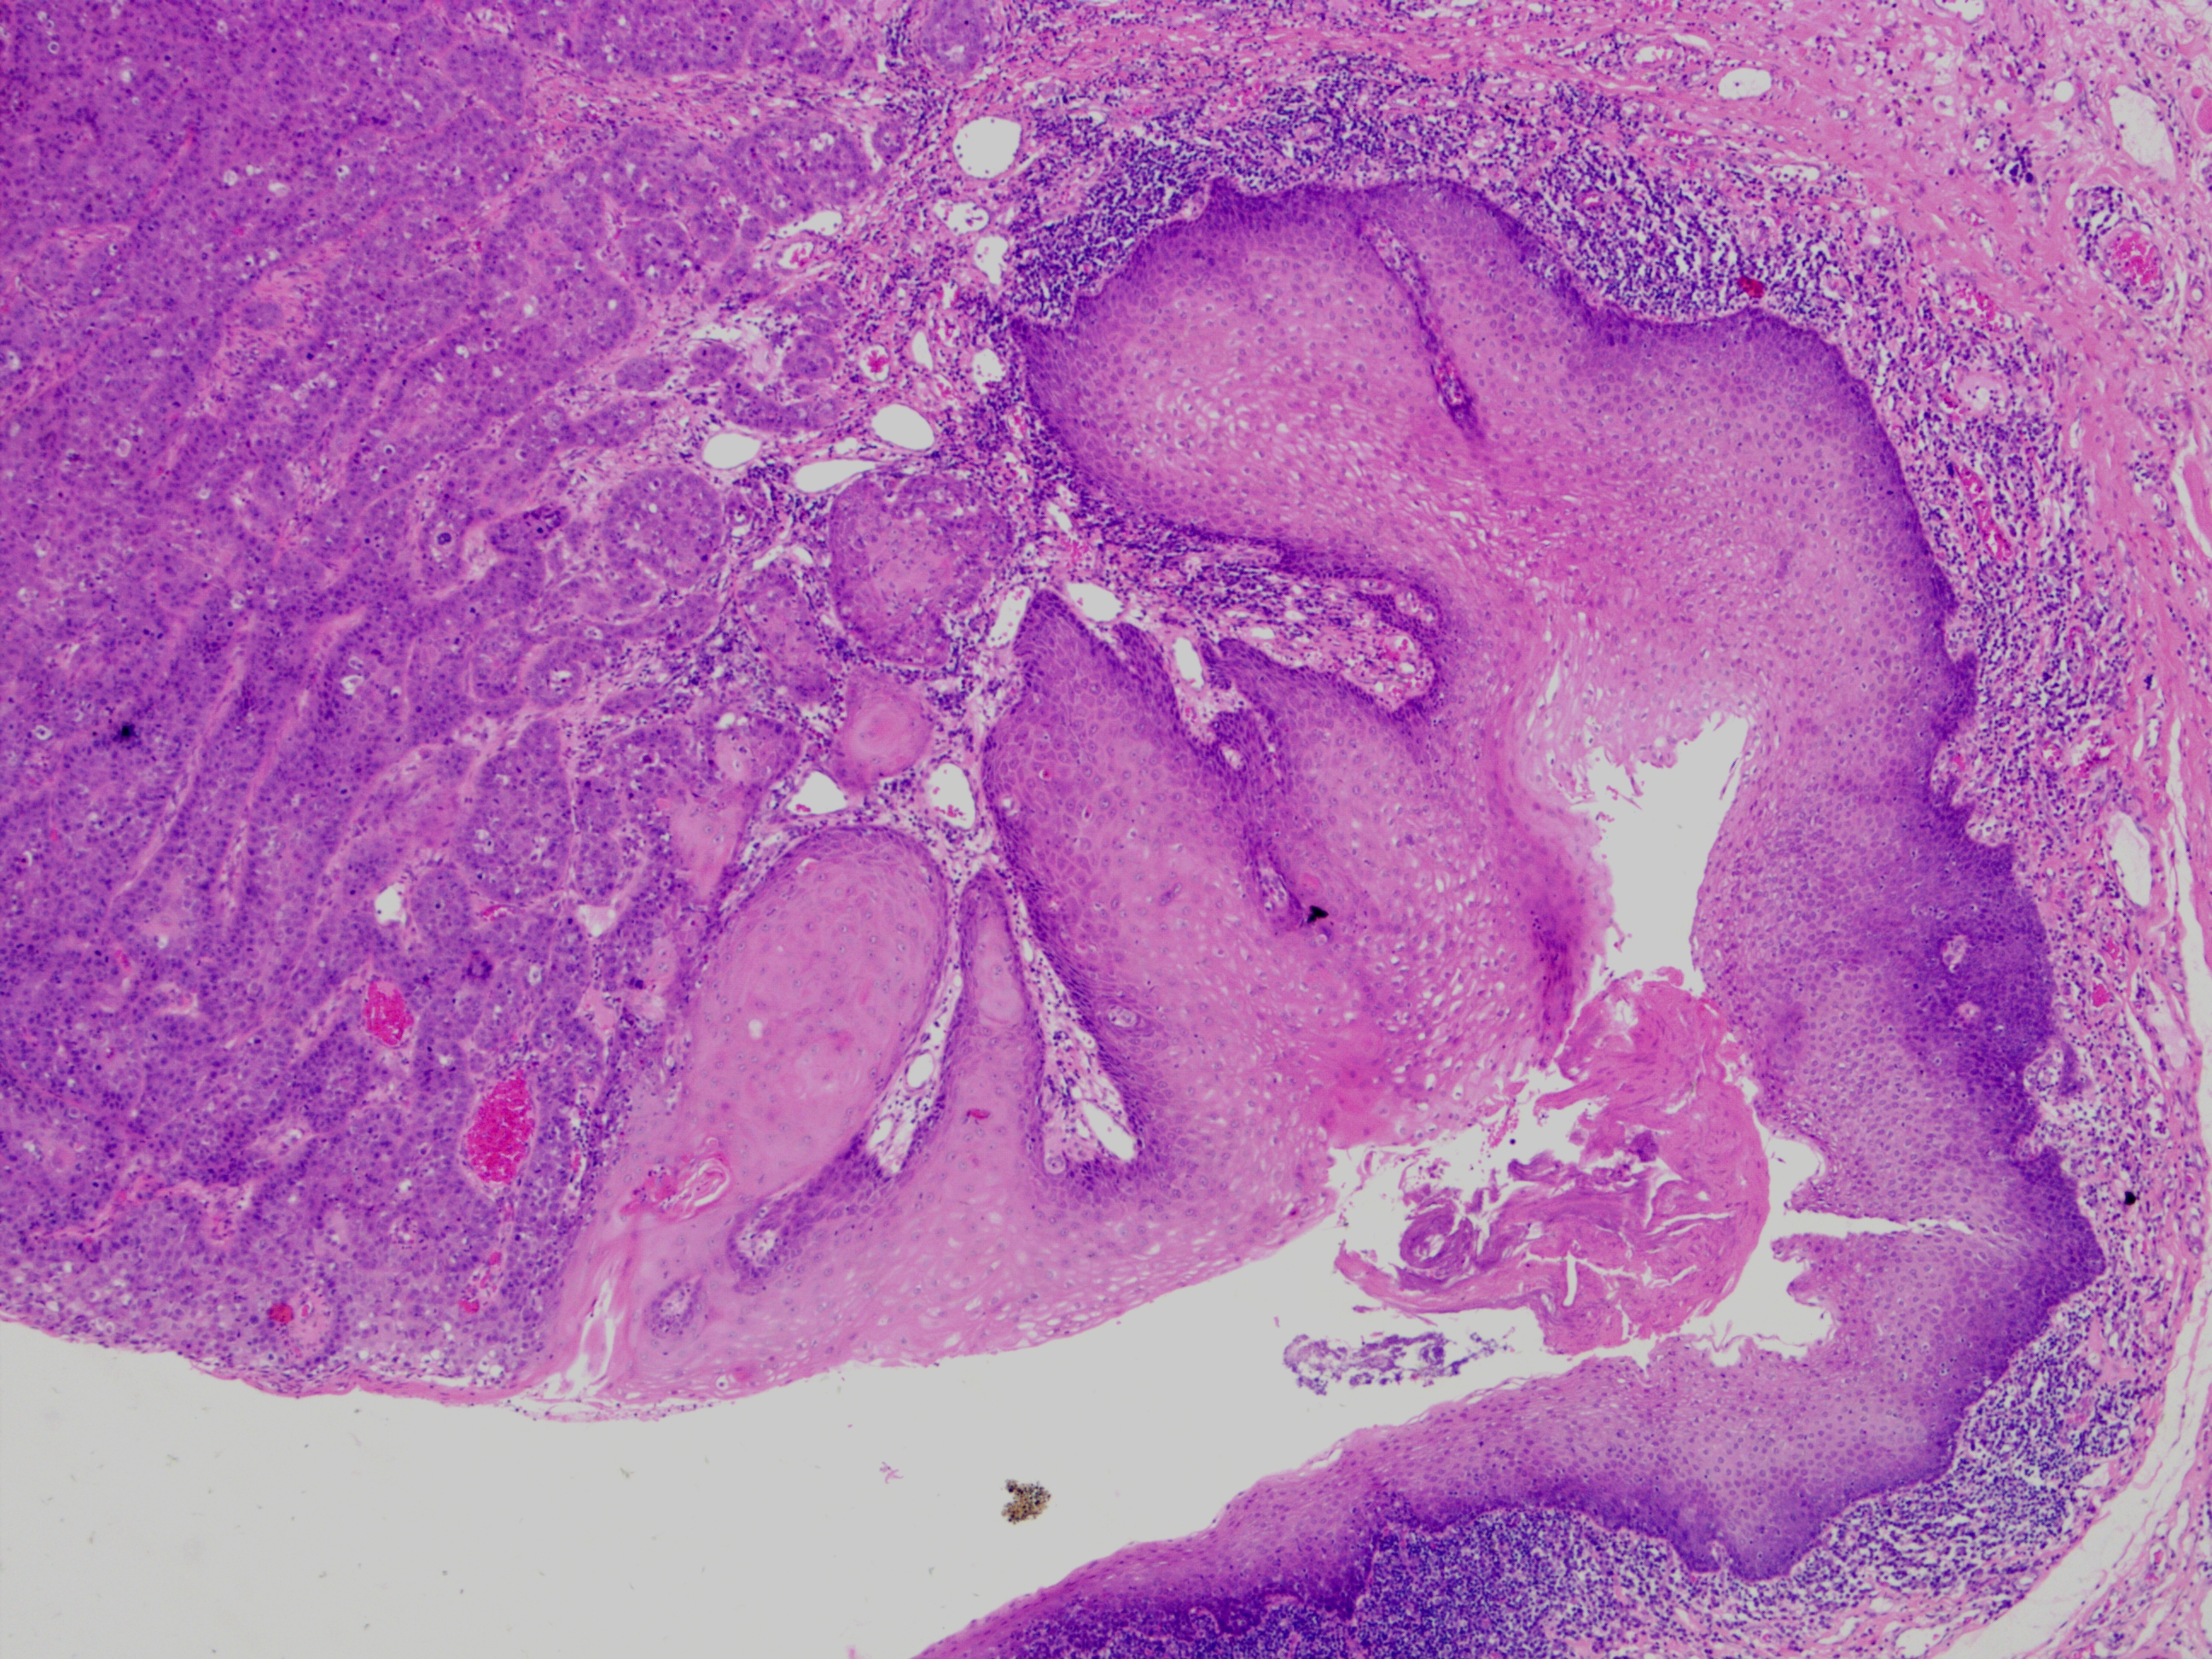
Figure 1. H&E, 4x objective.
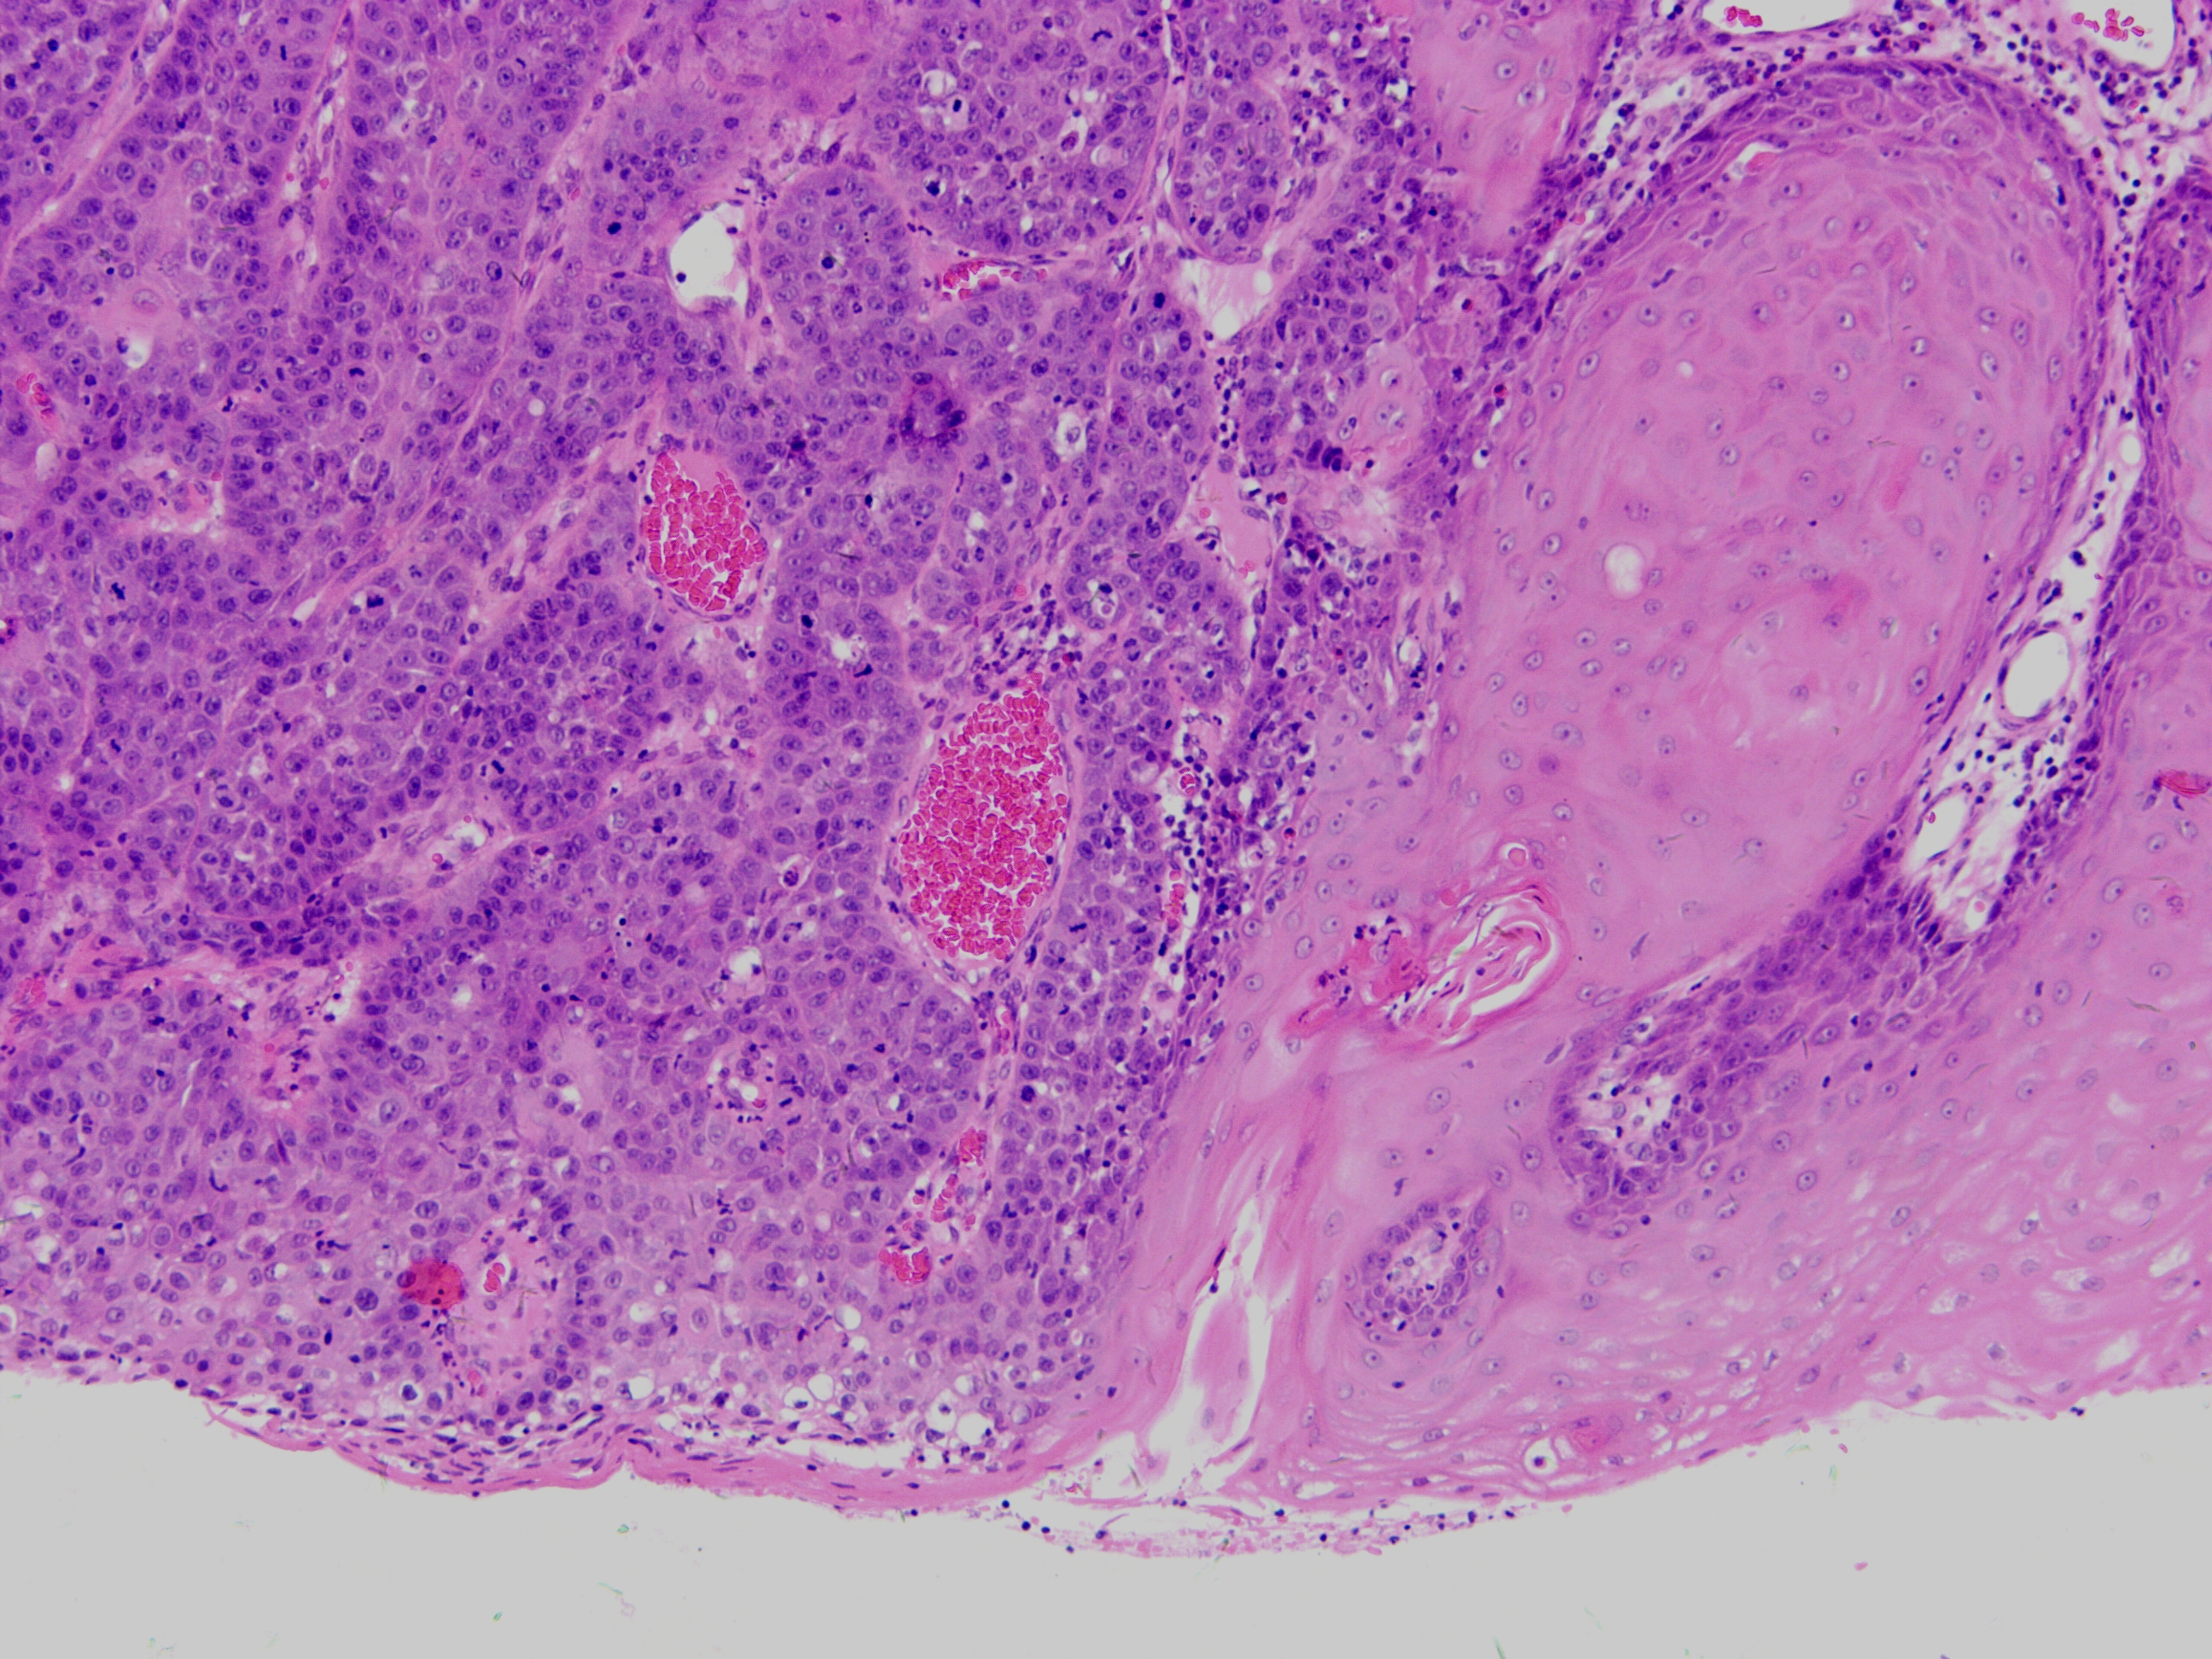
Figure 2. H&E, 10x objective.
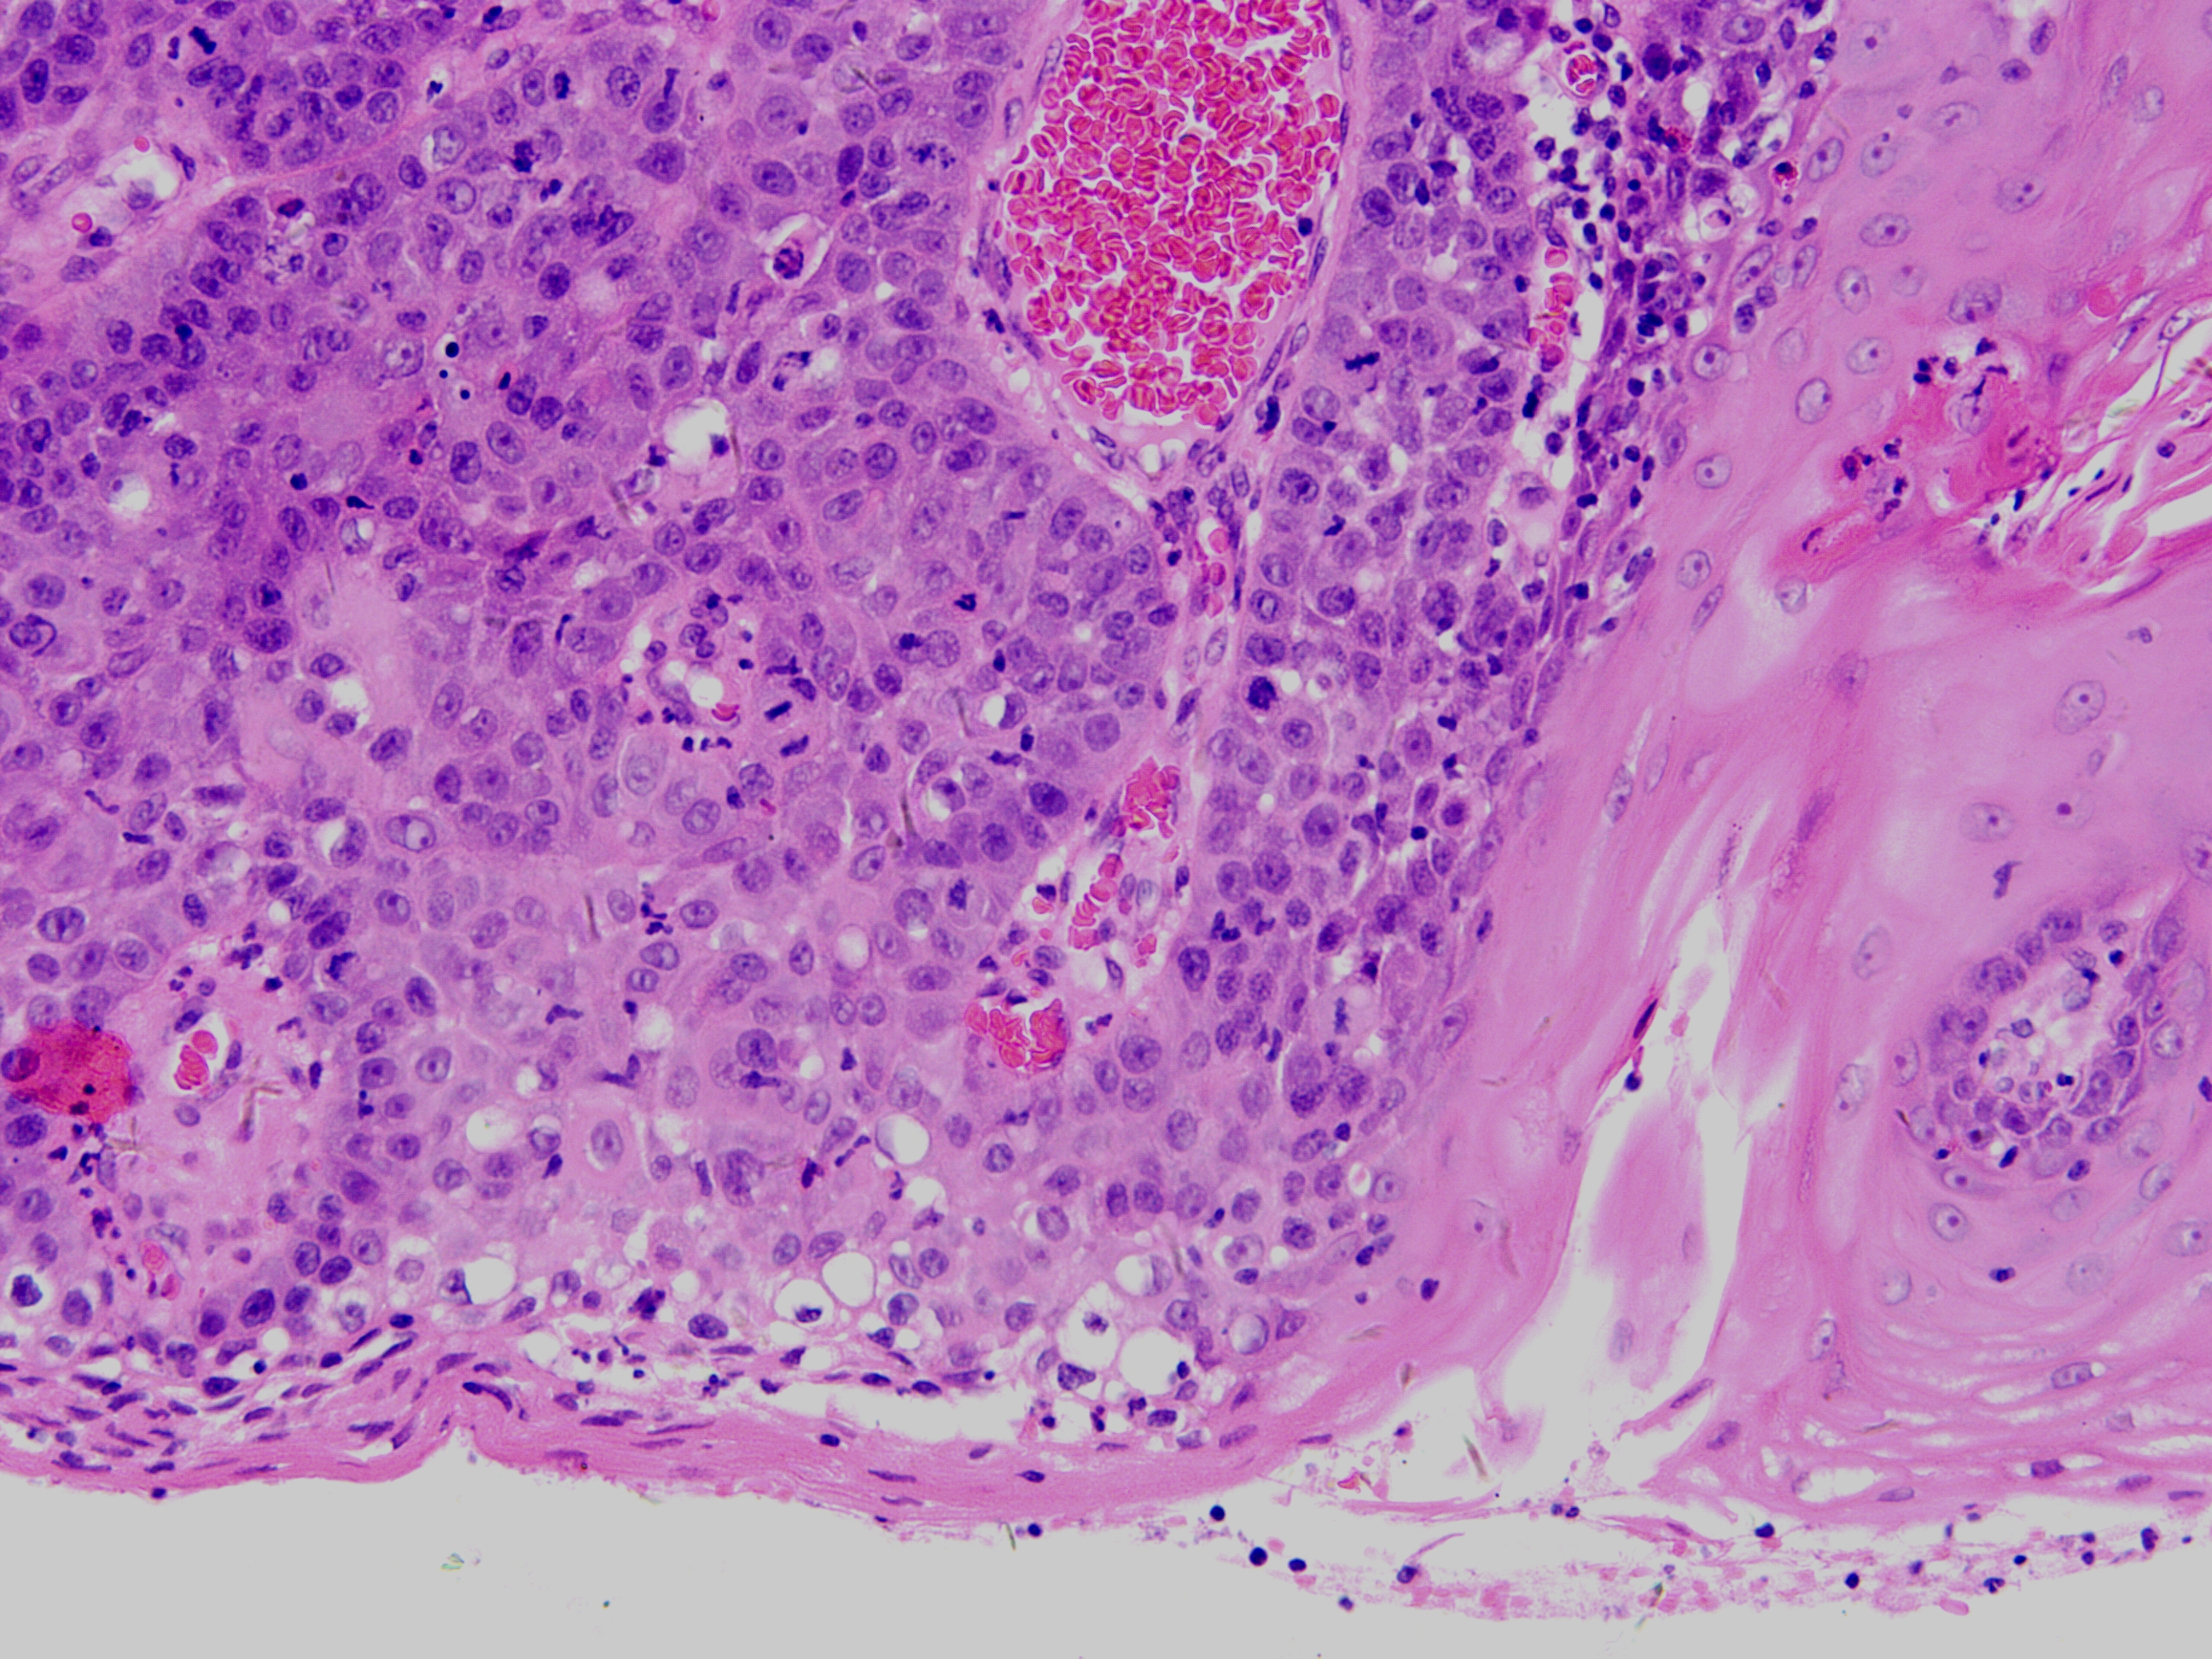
Figure 3. H&E, 20x objective.
H&E section from the tongue showing the tumor.
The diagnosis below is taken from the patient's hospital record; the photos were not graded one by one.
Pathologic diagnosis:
Moderately differentiated oral squamous cell carcinoma.